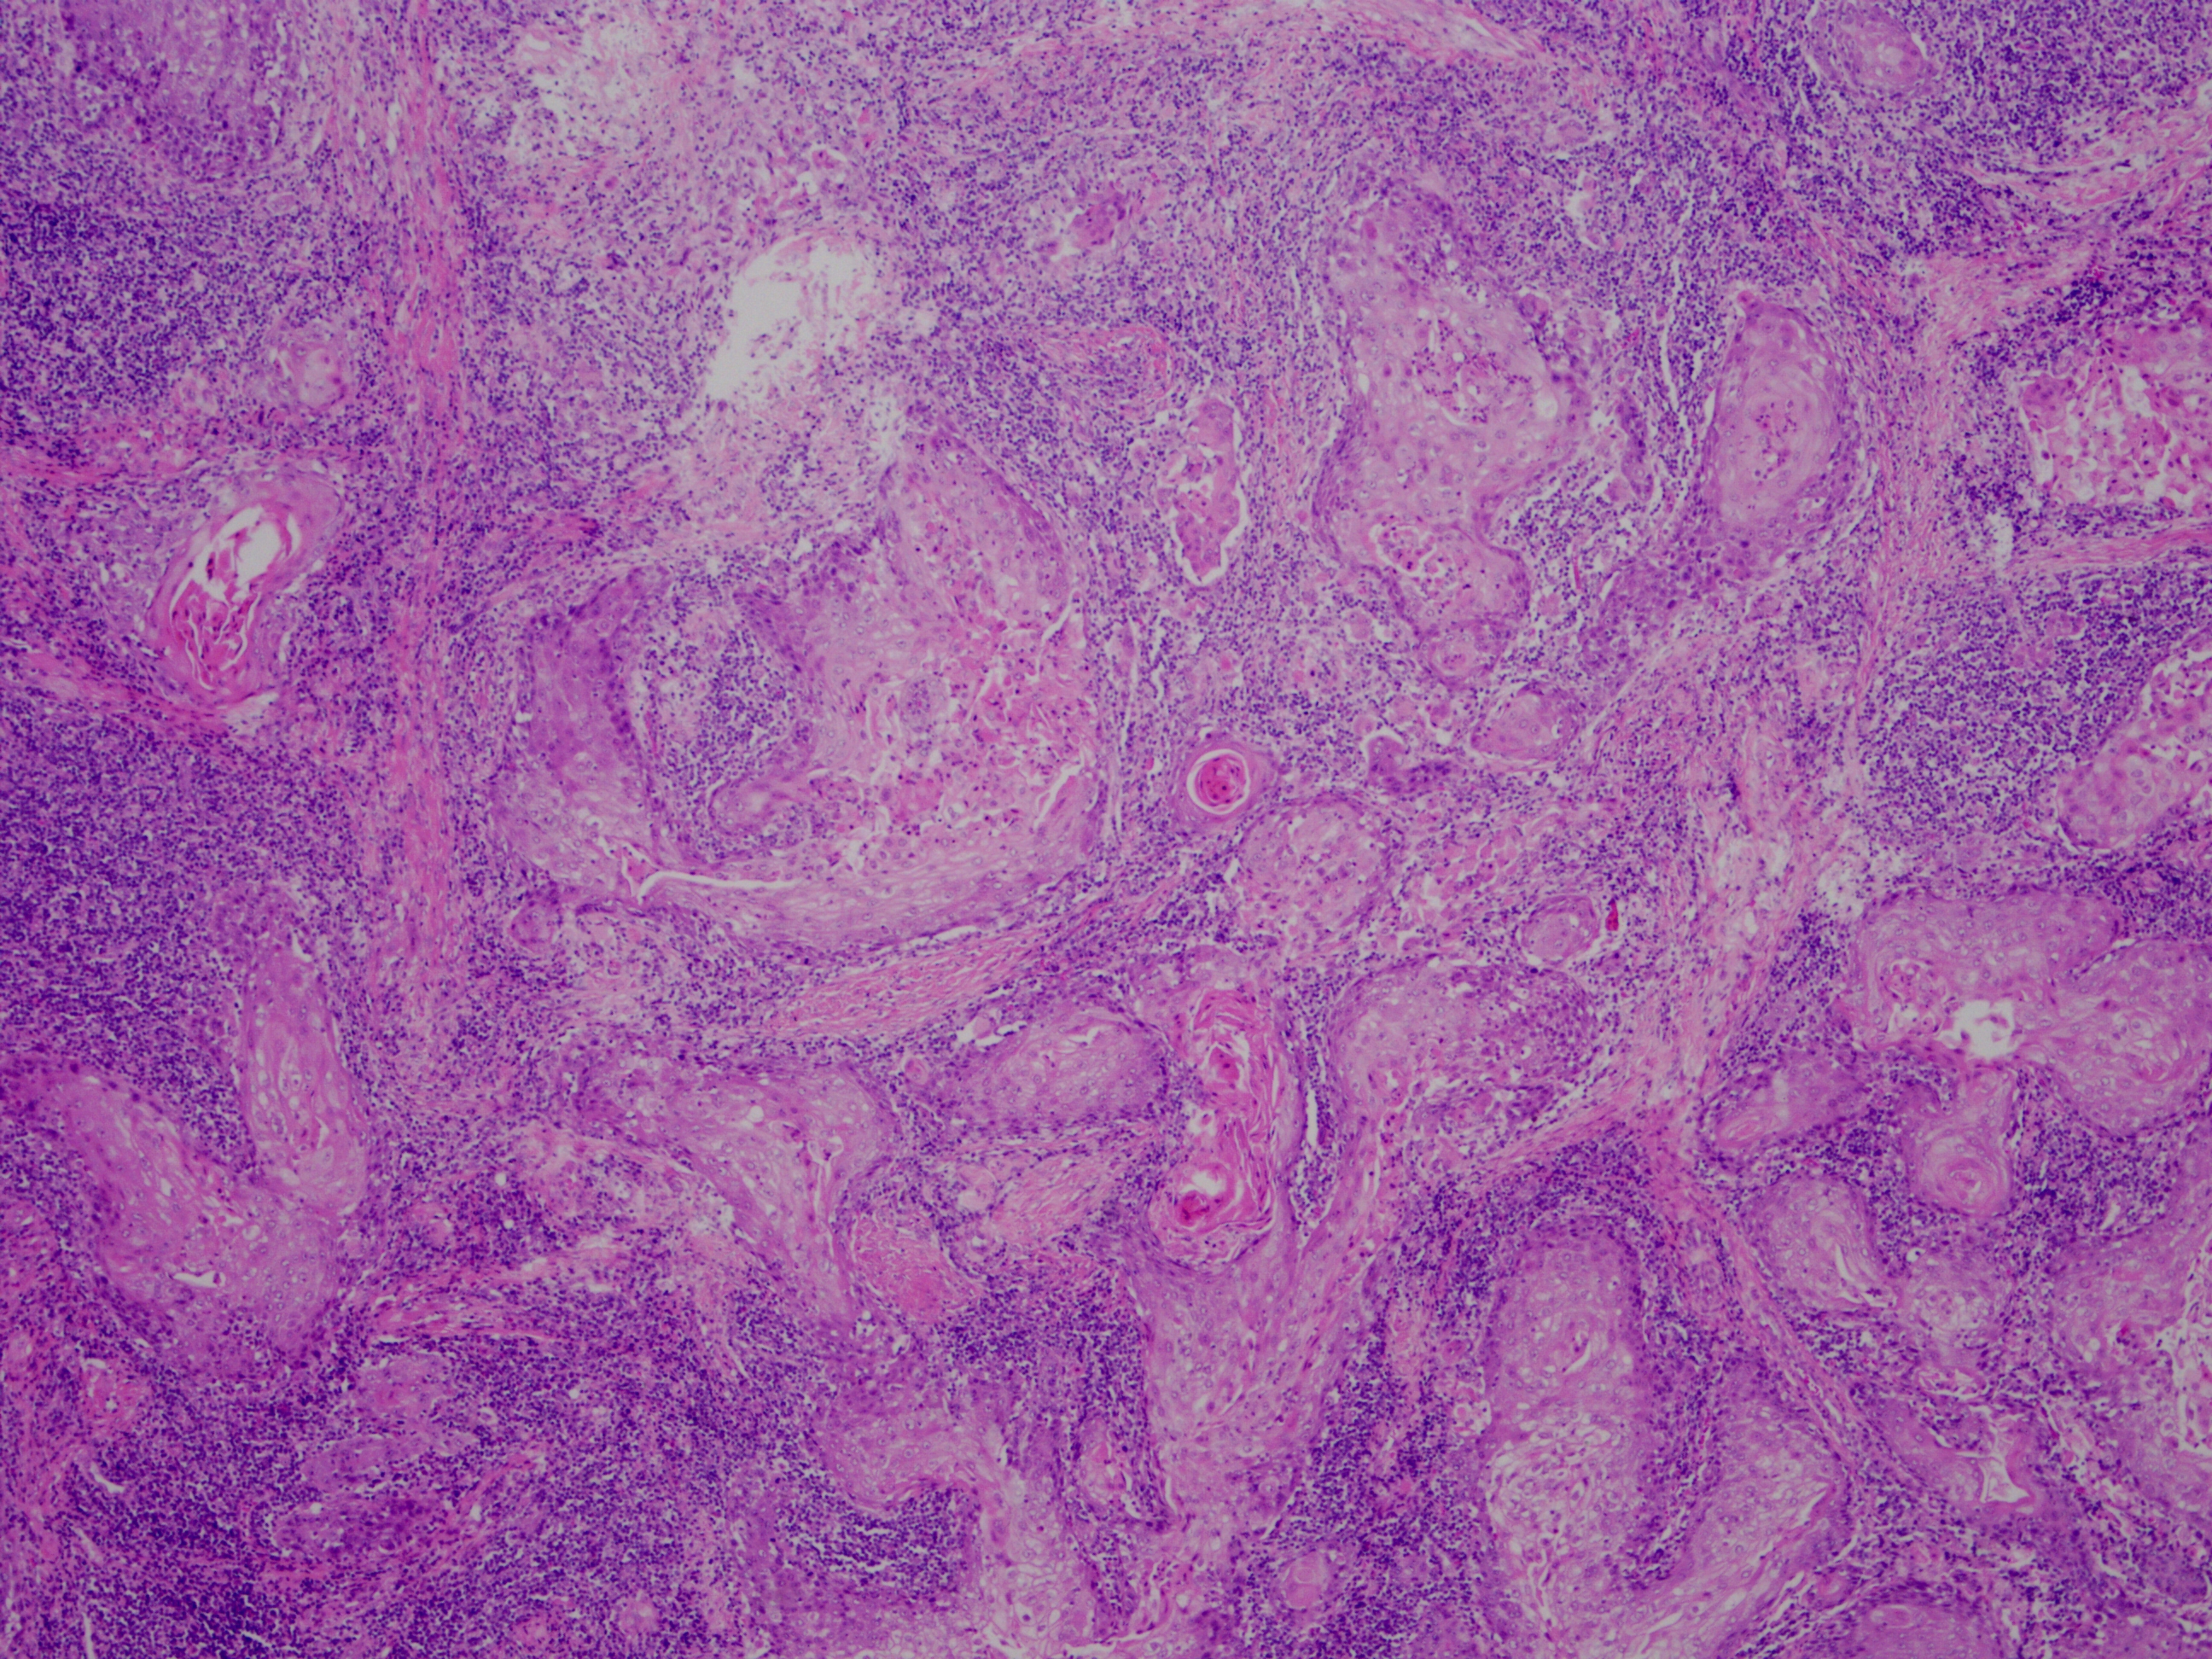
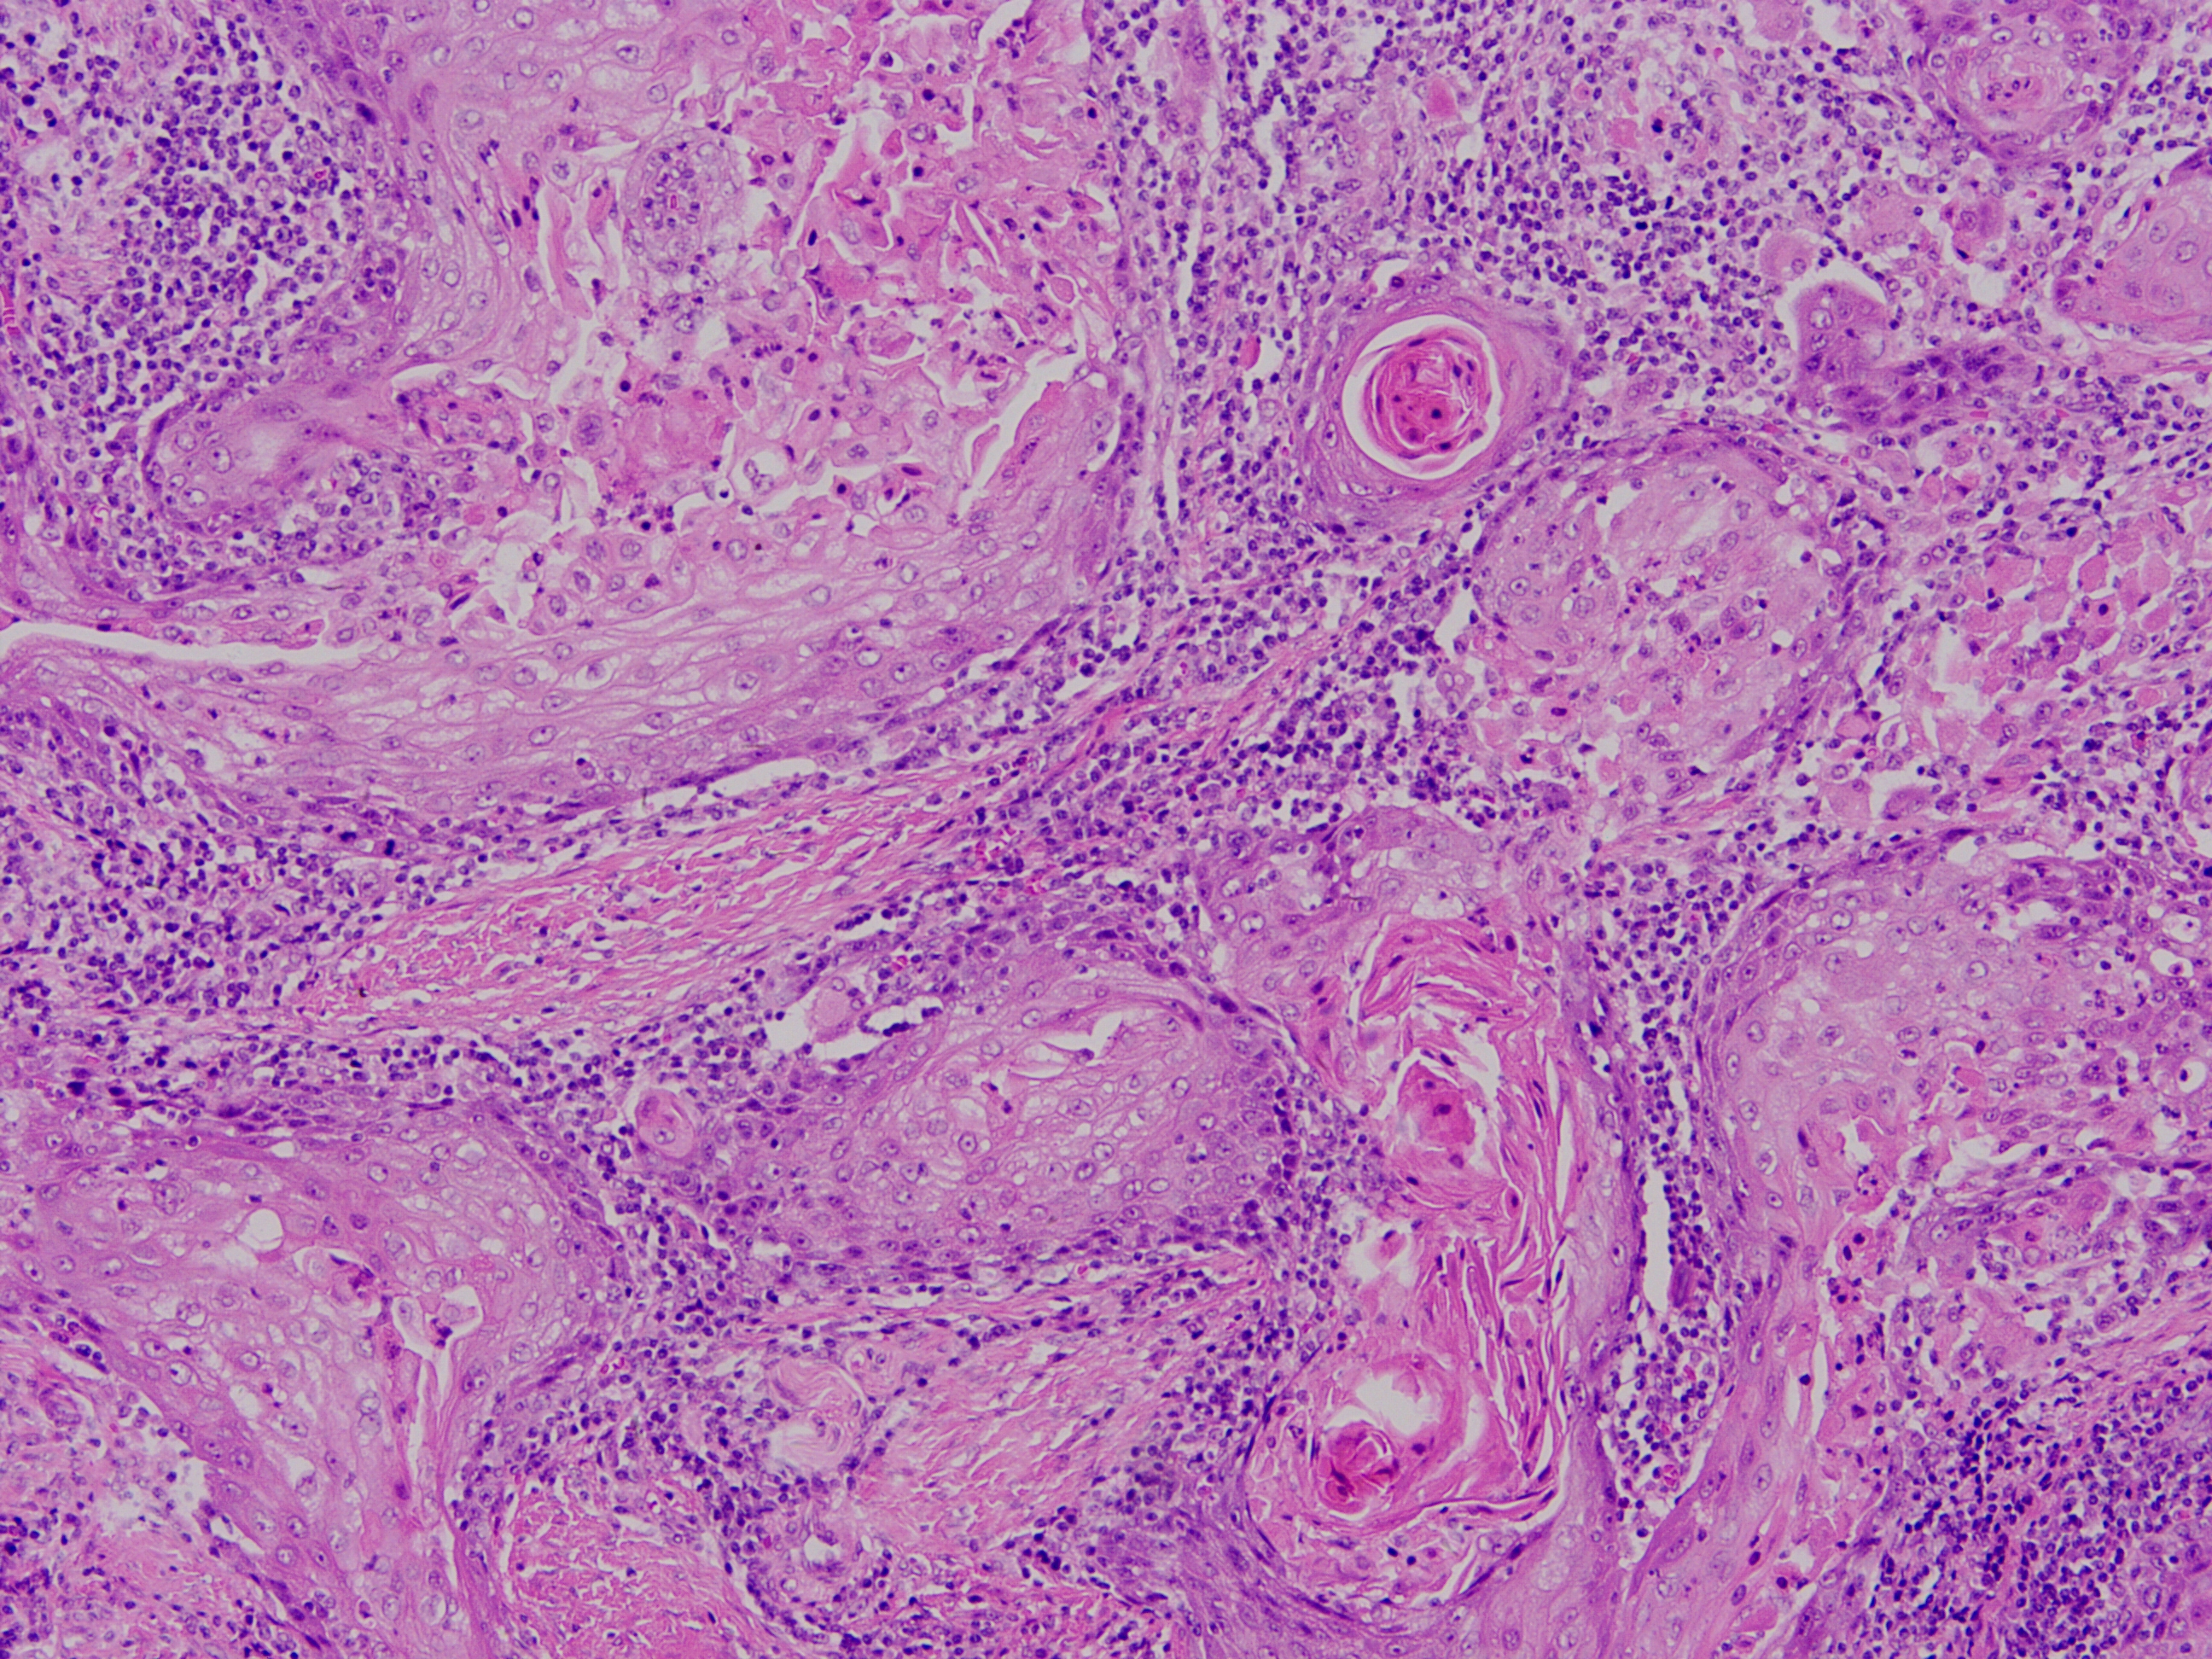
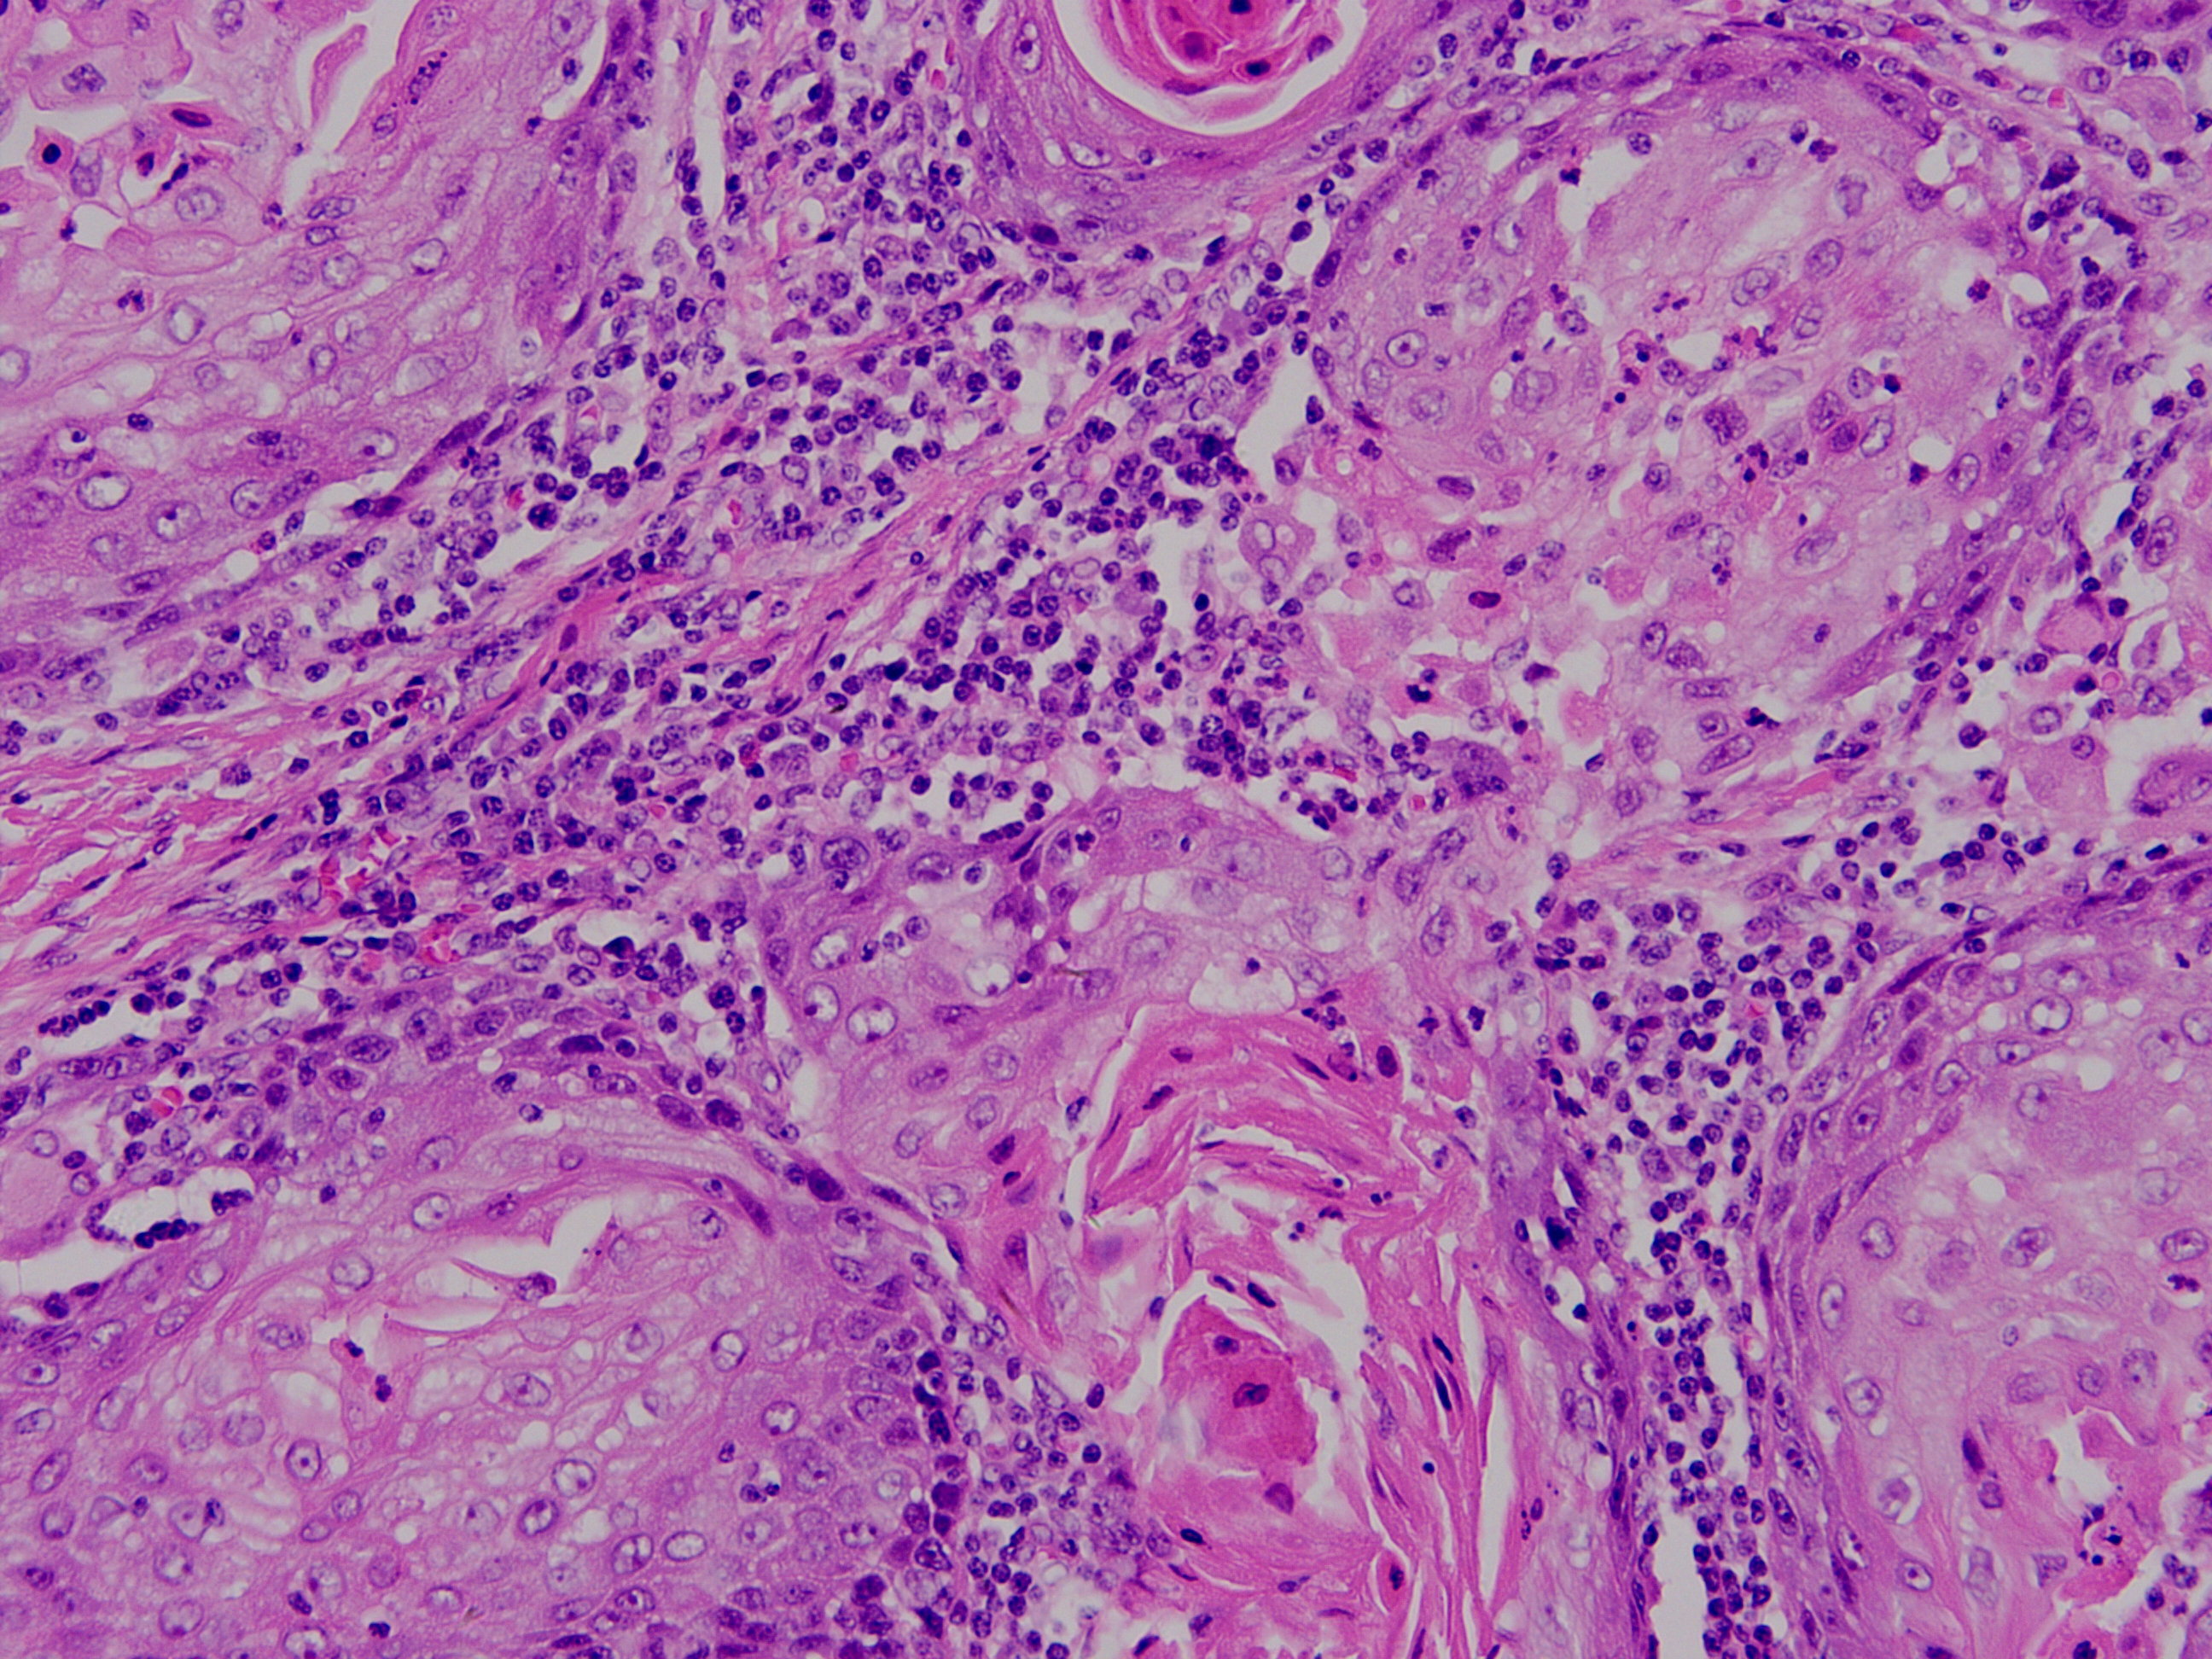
Histology of a lesion of the gingiva or jaw (H&E). The pathologist photographed the core of the tumor at ×40, ×100 and ×200, in that order.
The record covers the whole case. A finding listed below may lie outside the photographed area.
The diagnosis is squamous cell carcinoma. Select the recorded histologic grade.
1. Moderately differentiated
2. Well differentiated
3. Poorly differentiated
Answer: 2. Well differentiated.
The patient's record lists regional lymph node metastasis. There is no record of vascular invasion or perineural invasion. The record gives the surgical margin as clear of tumor.